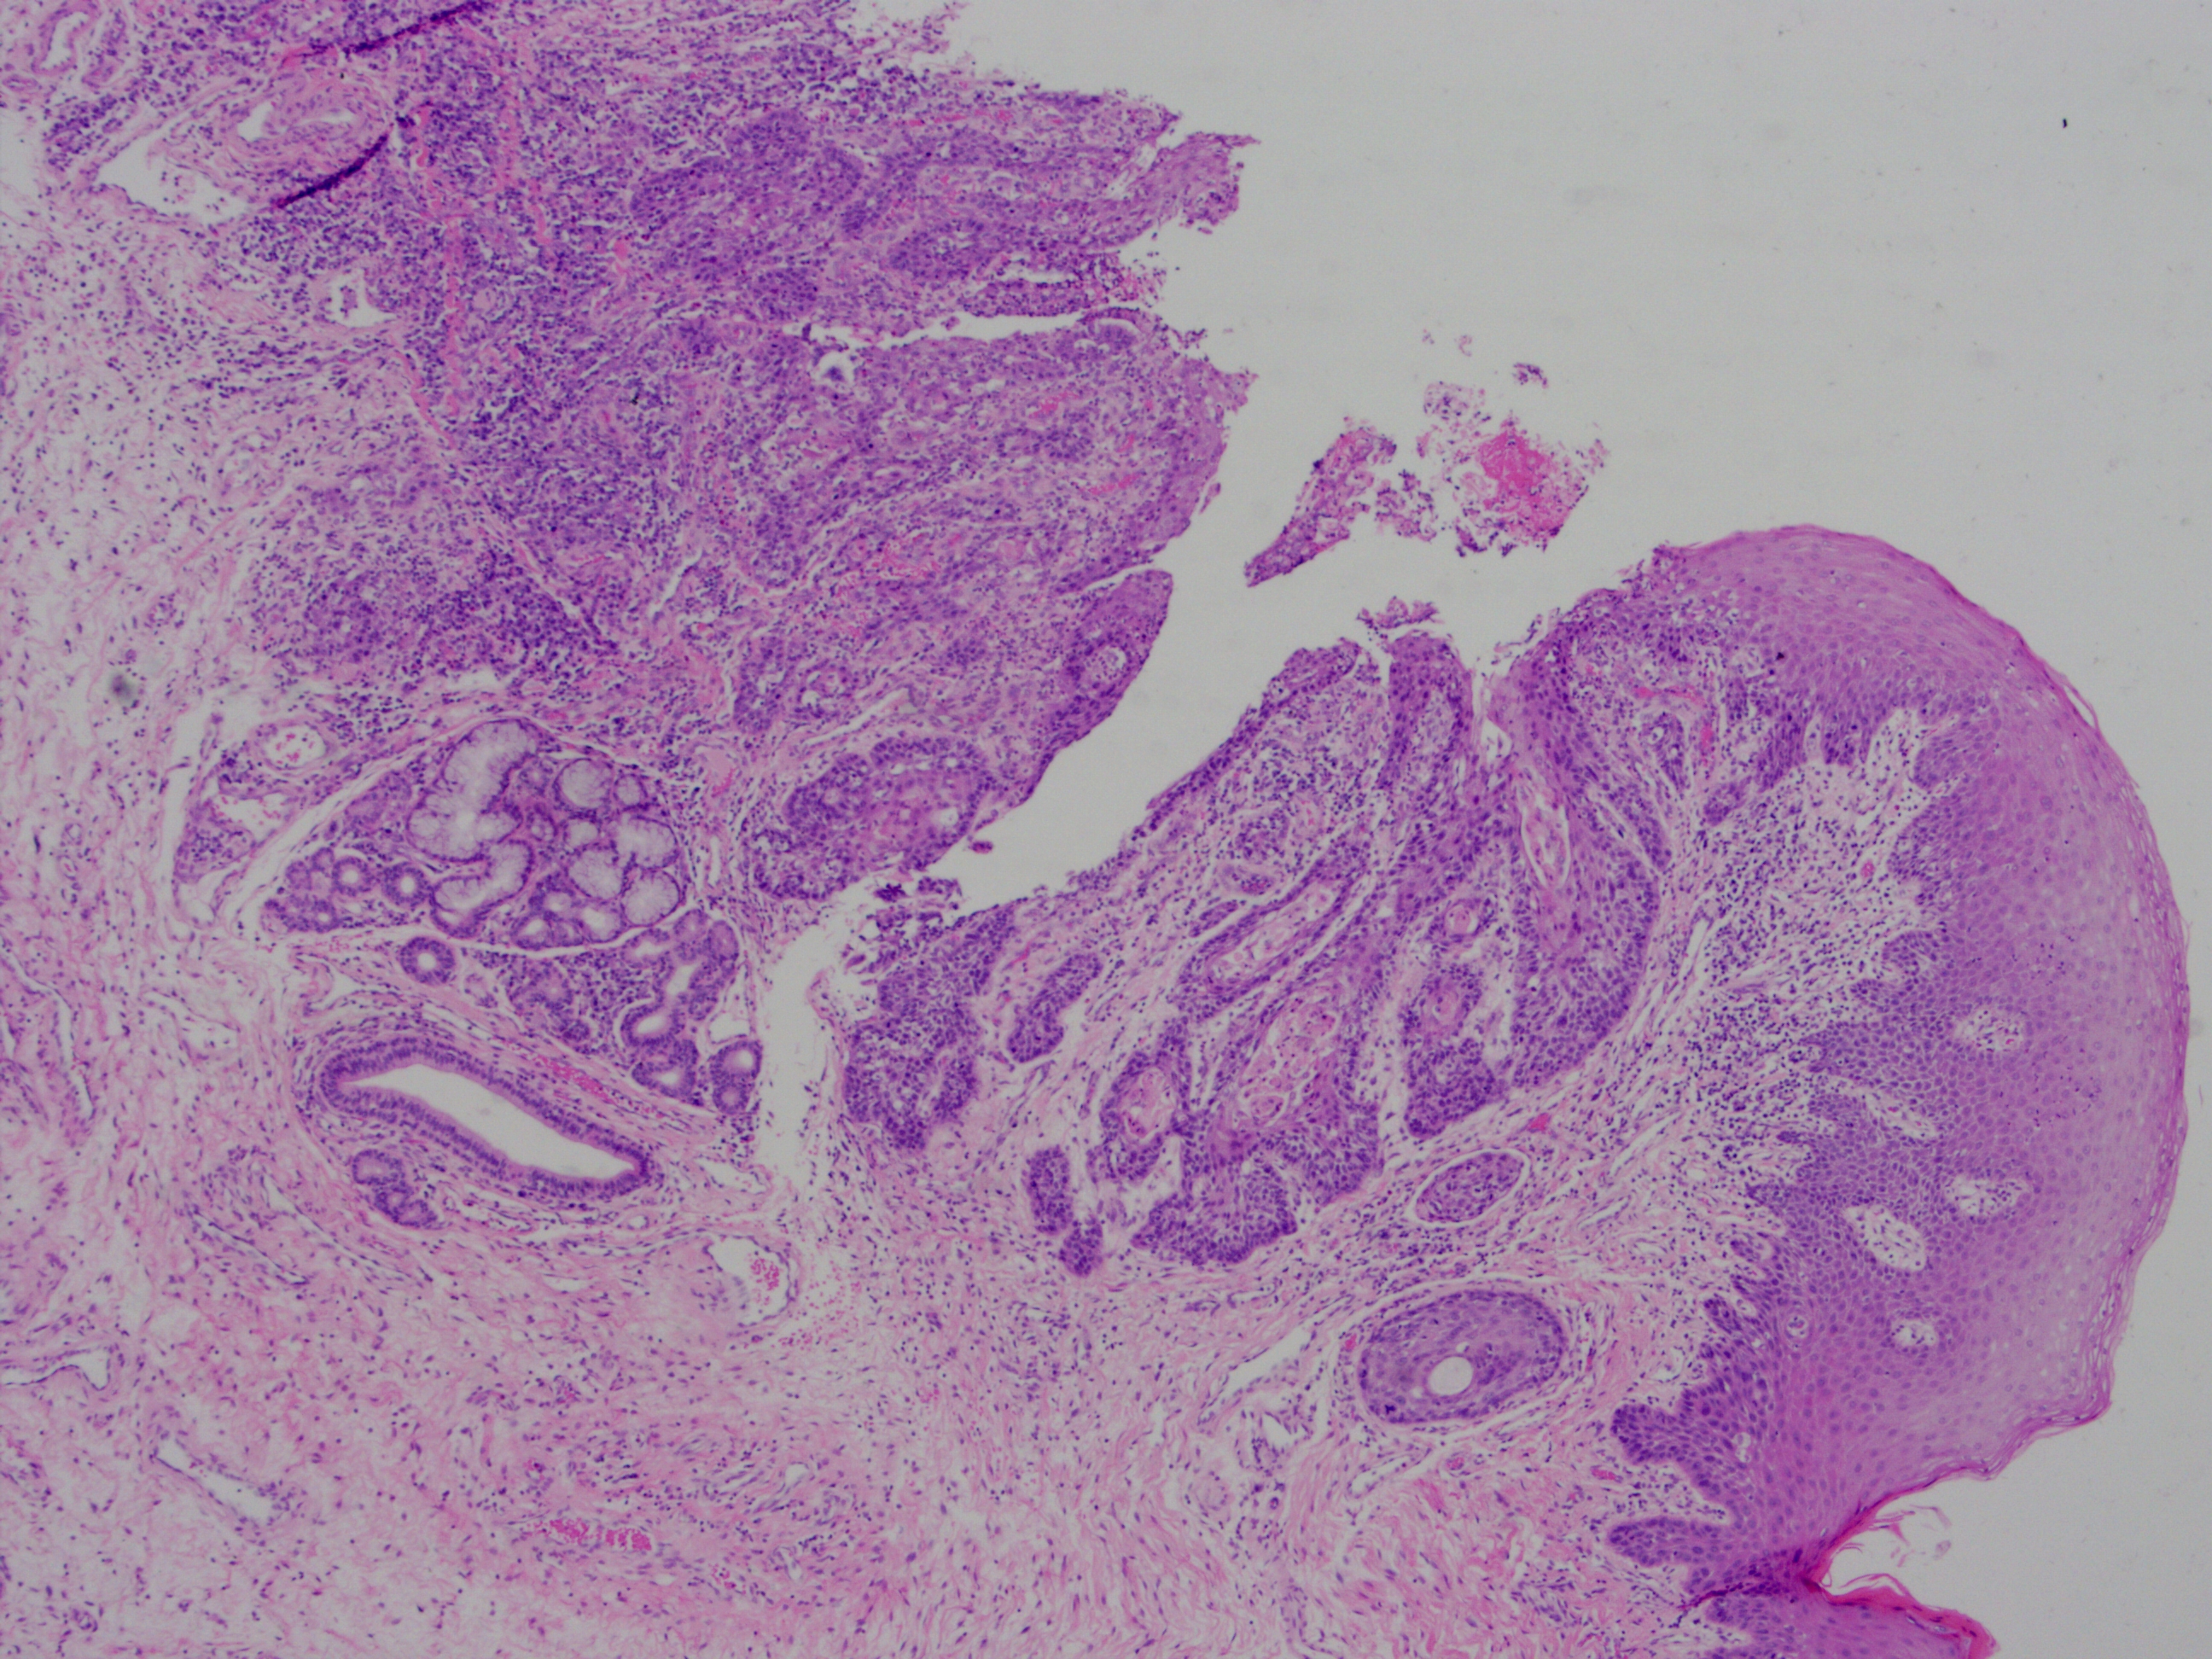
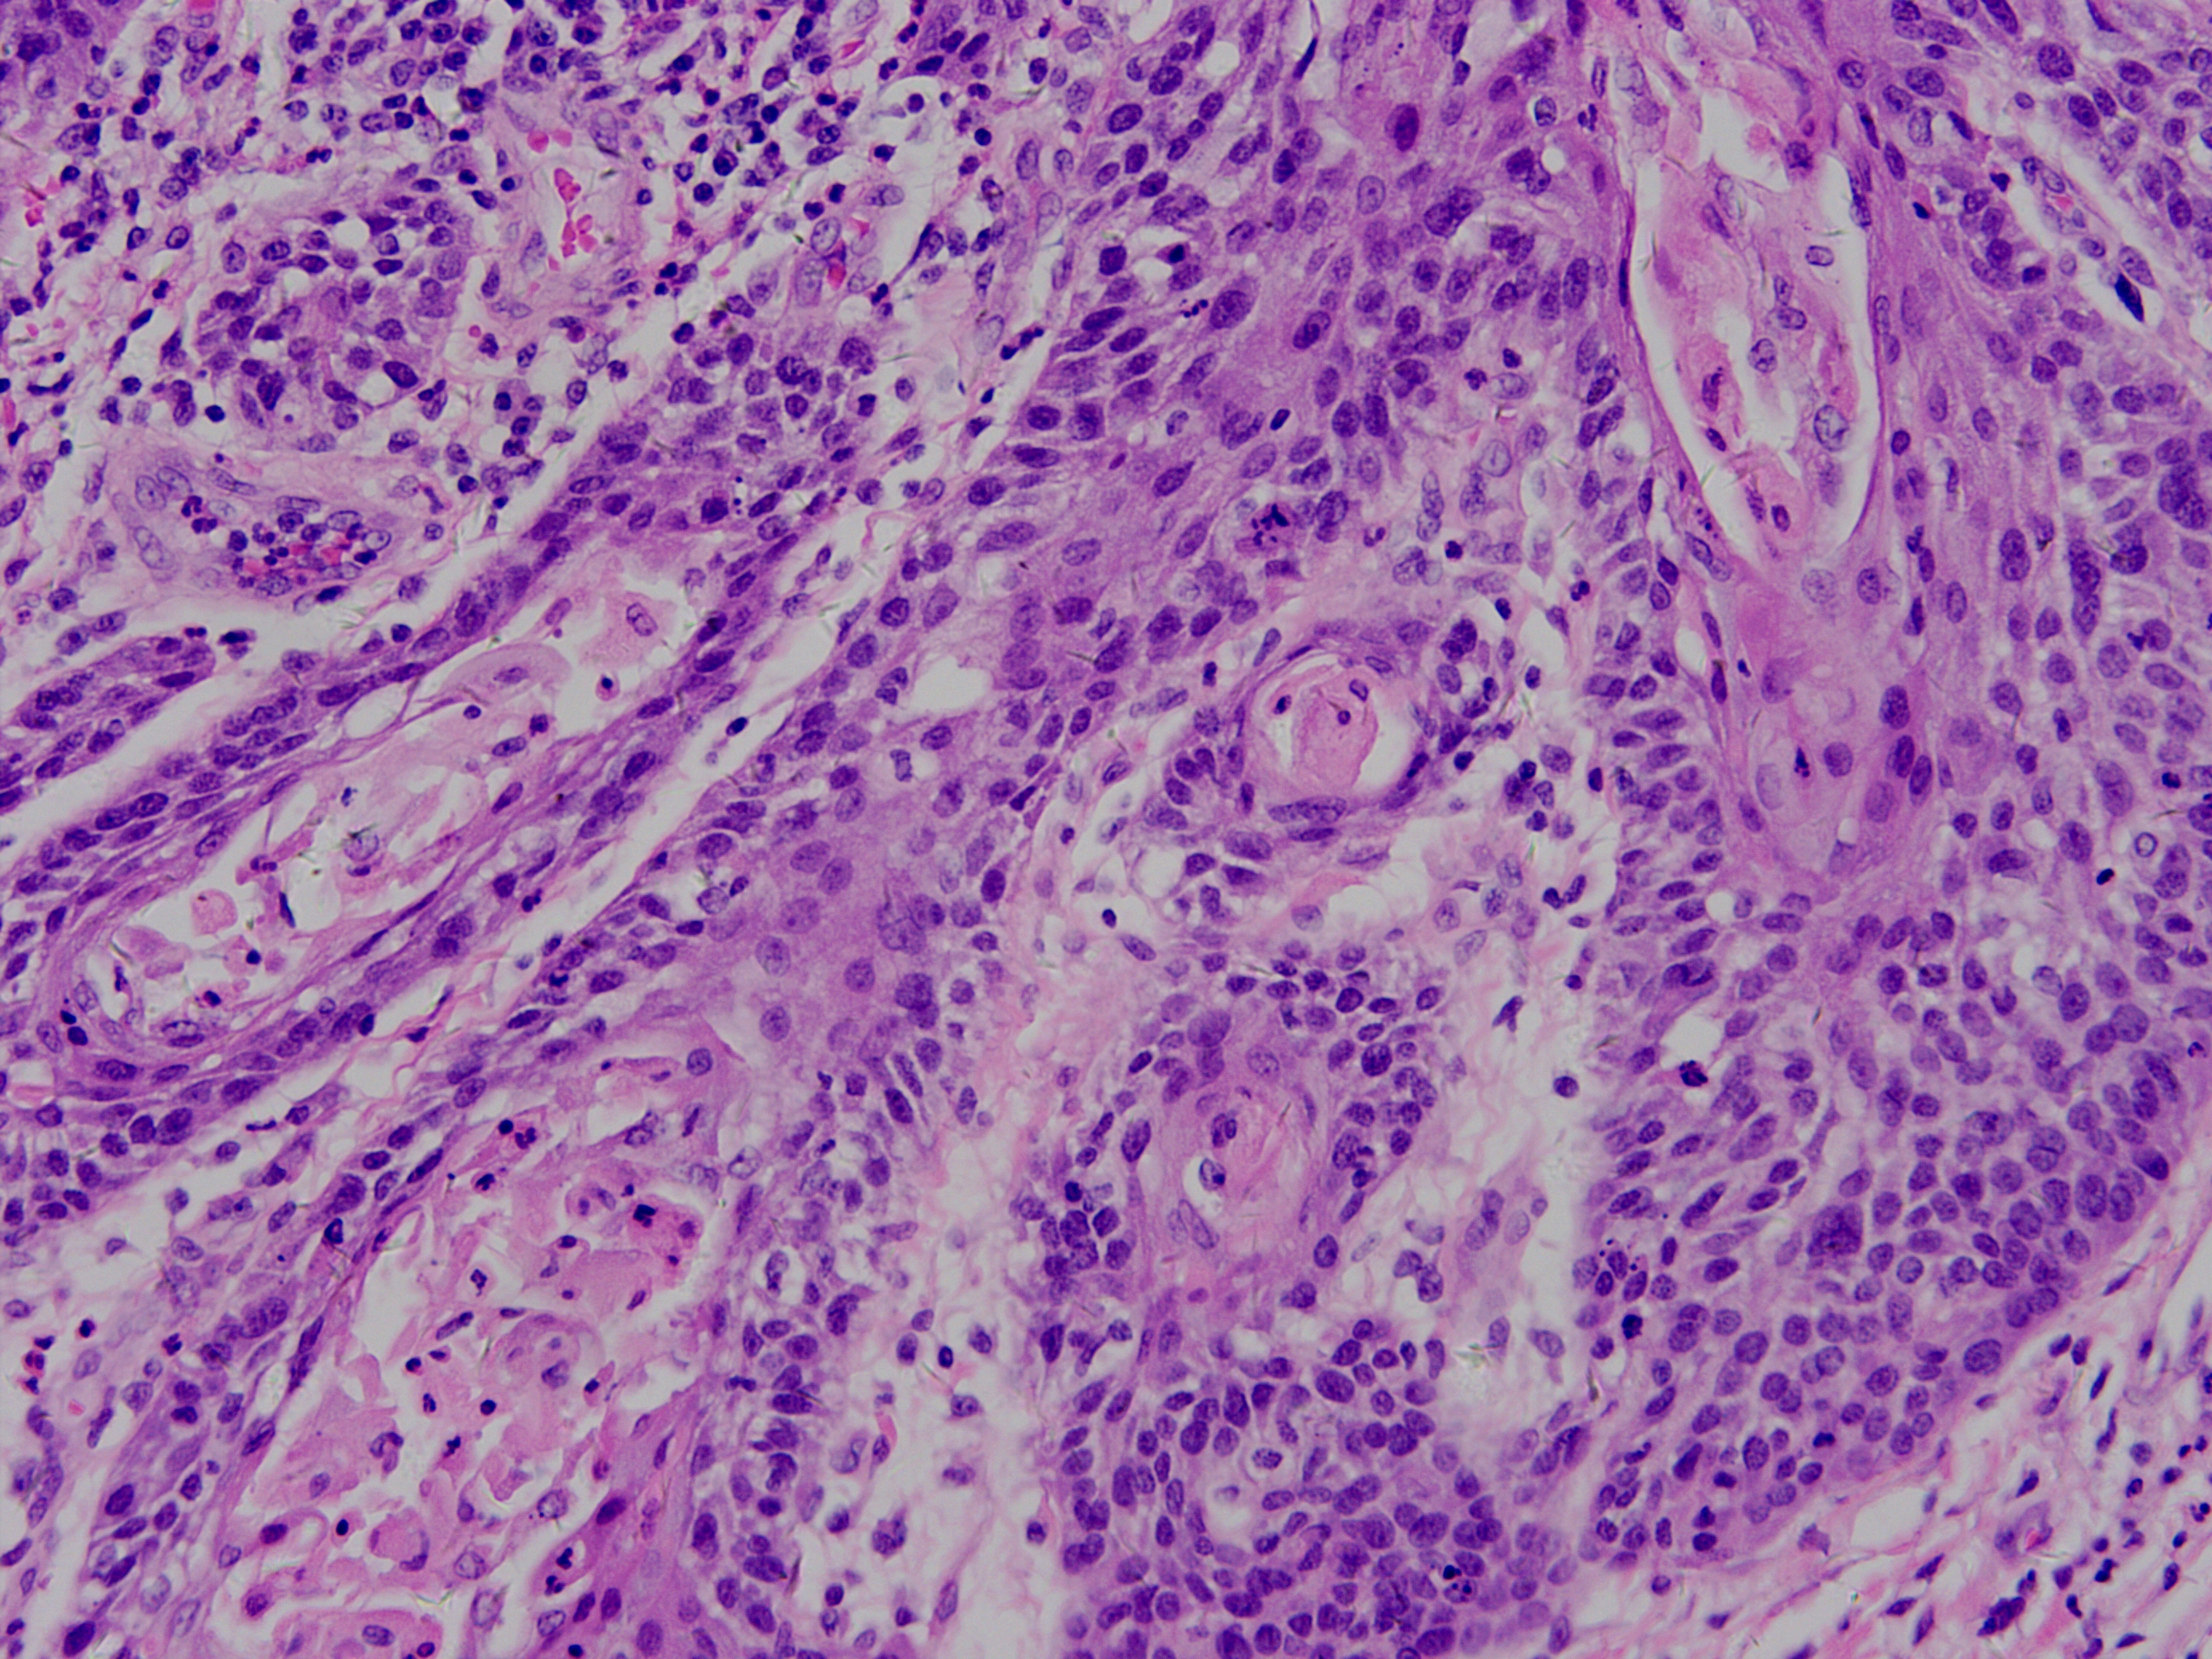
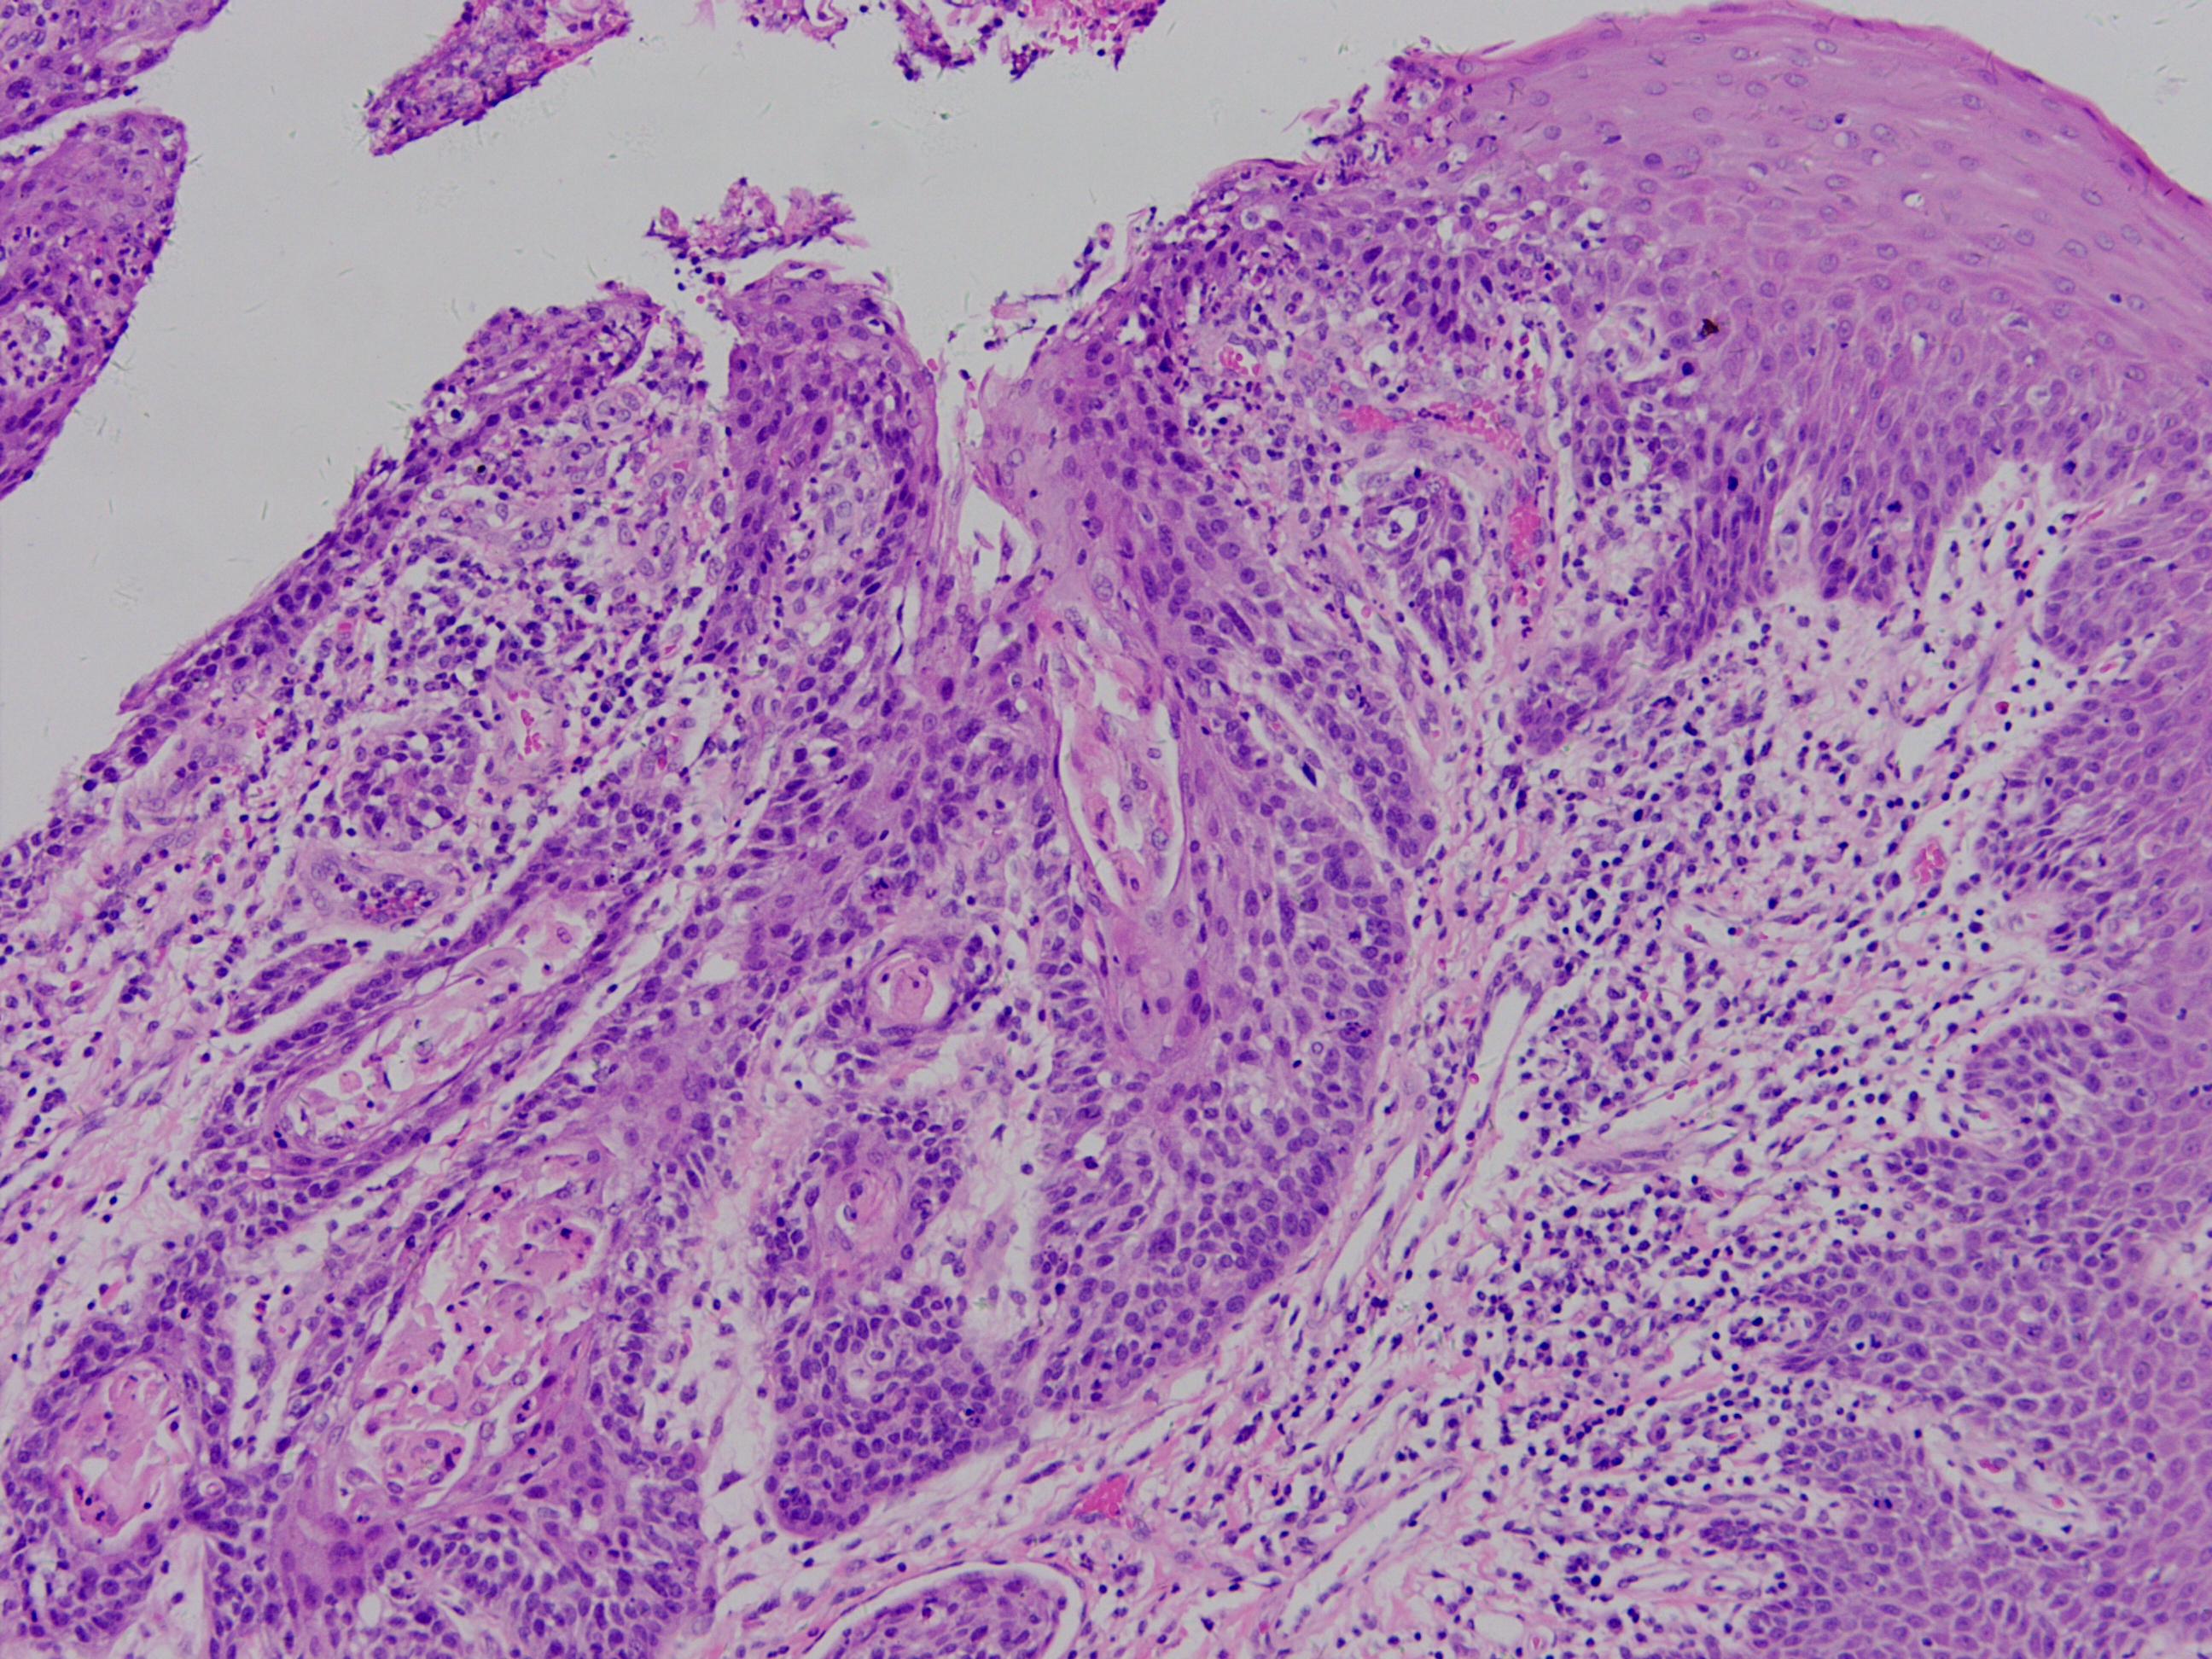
Formalin-fixed, paraffin-embedded tissue from the tongue, stained with H&E; three views of one area from the lesion at ×40, ×200 and ×100, in that order.
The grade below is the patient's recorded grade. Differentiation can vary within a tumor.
The diagnosis is moderately differentiated squamous cell carcinoma (G2).